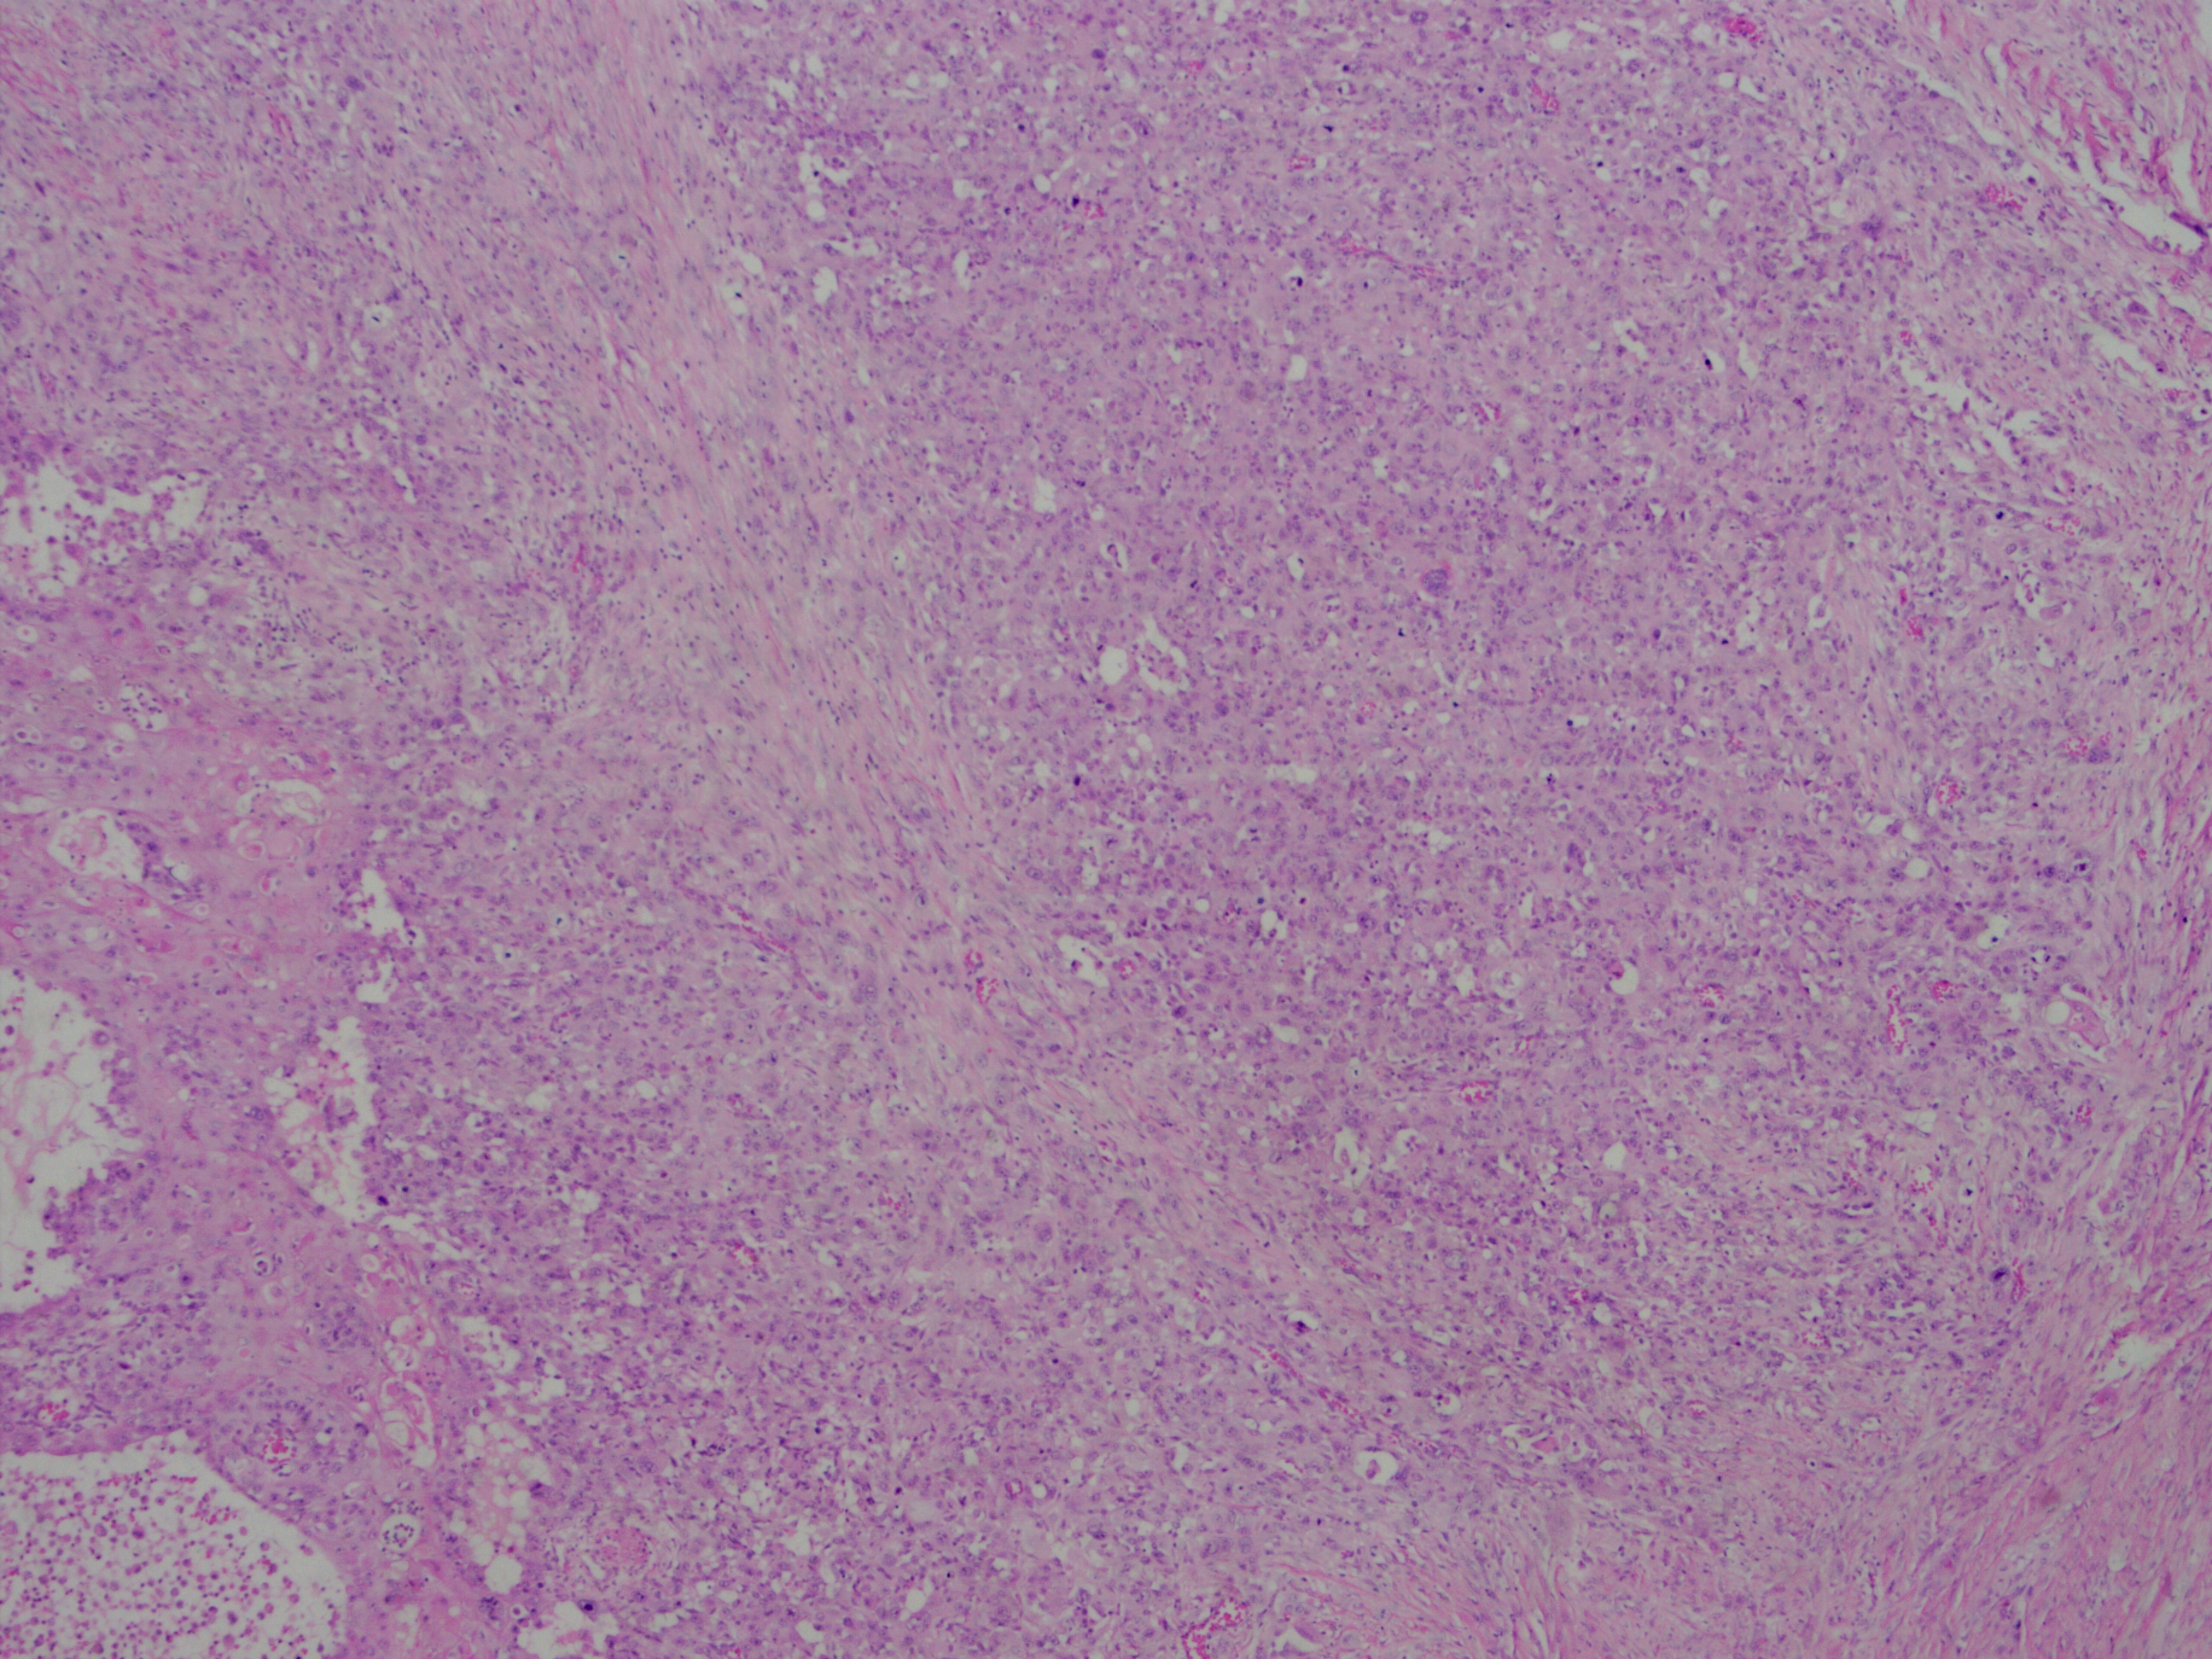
Above: original magnification ×40.
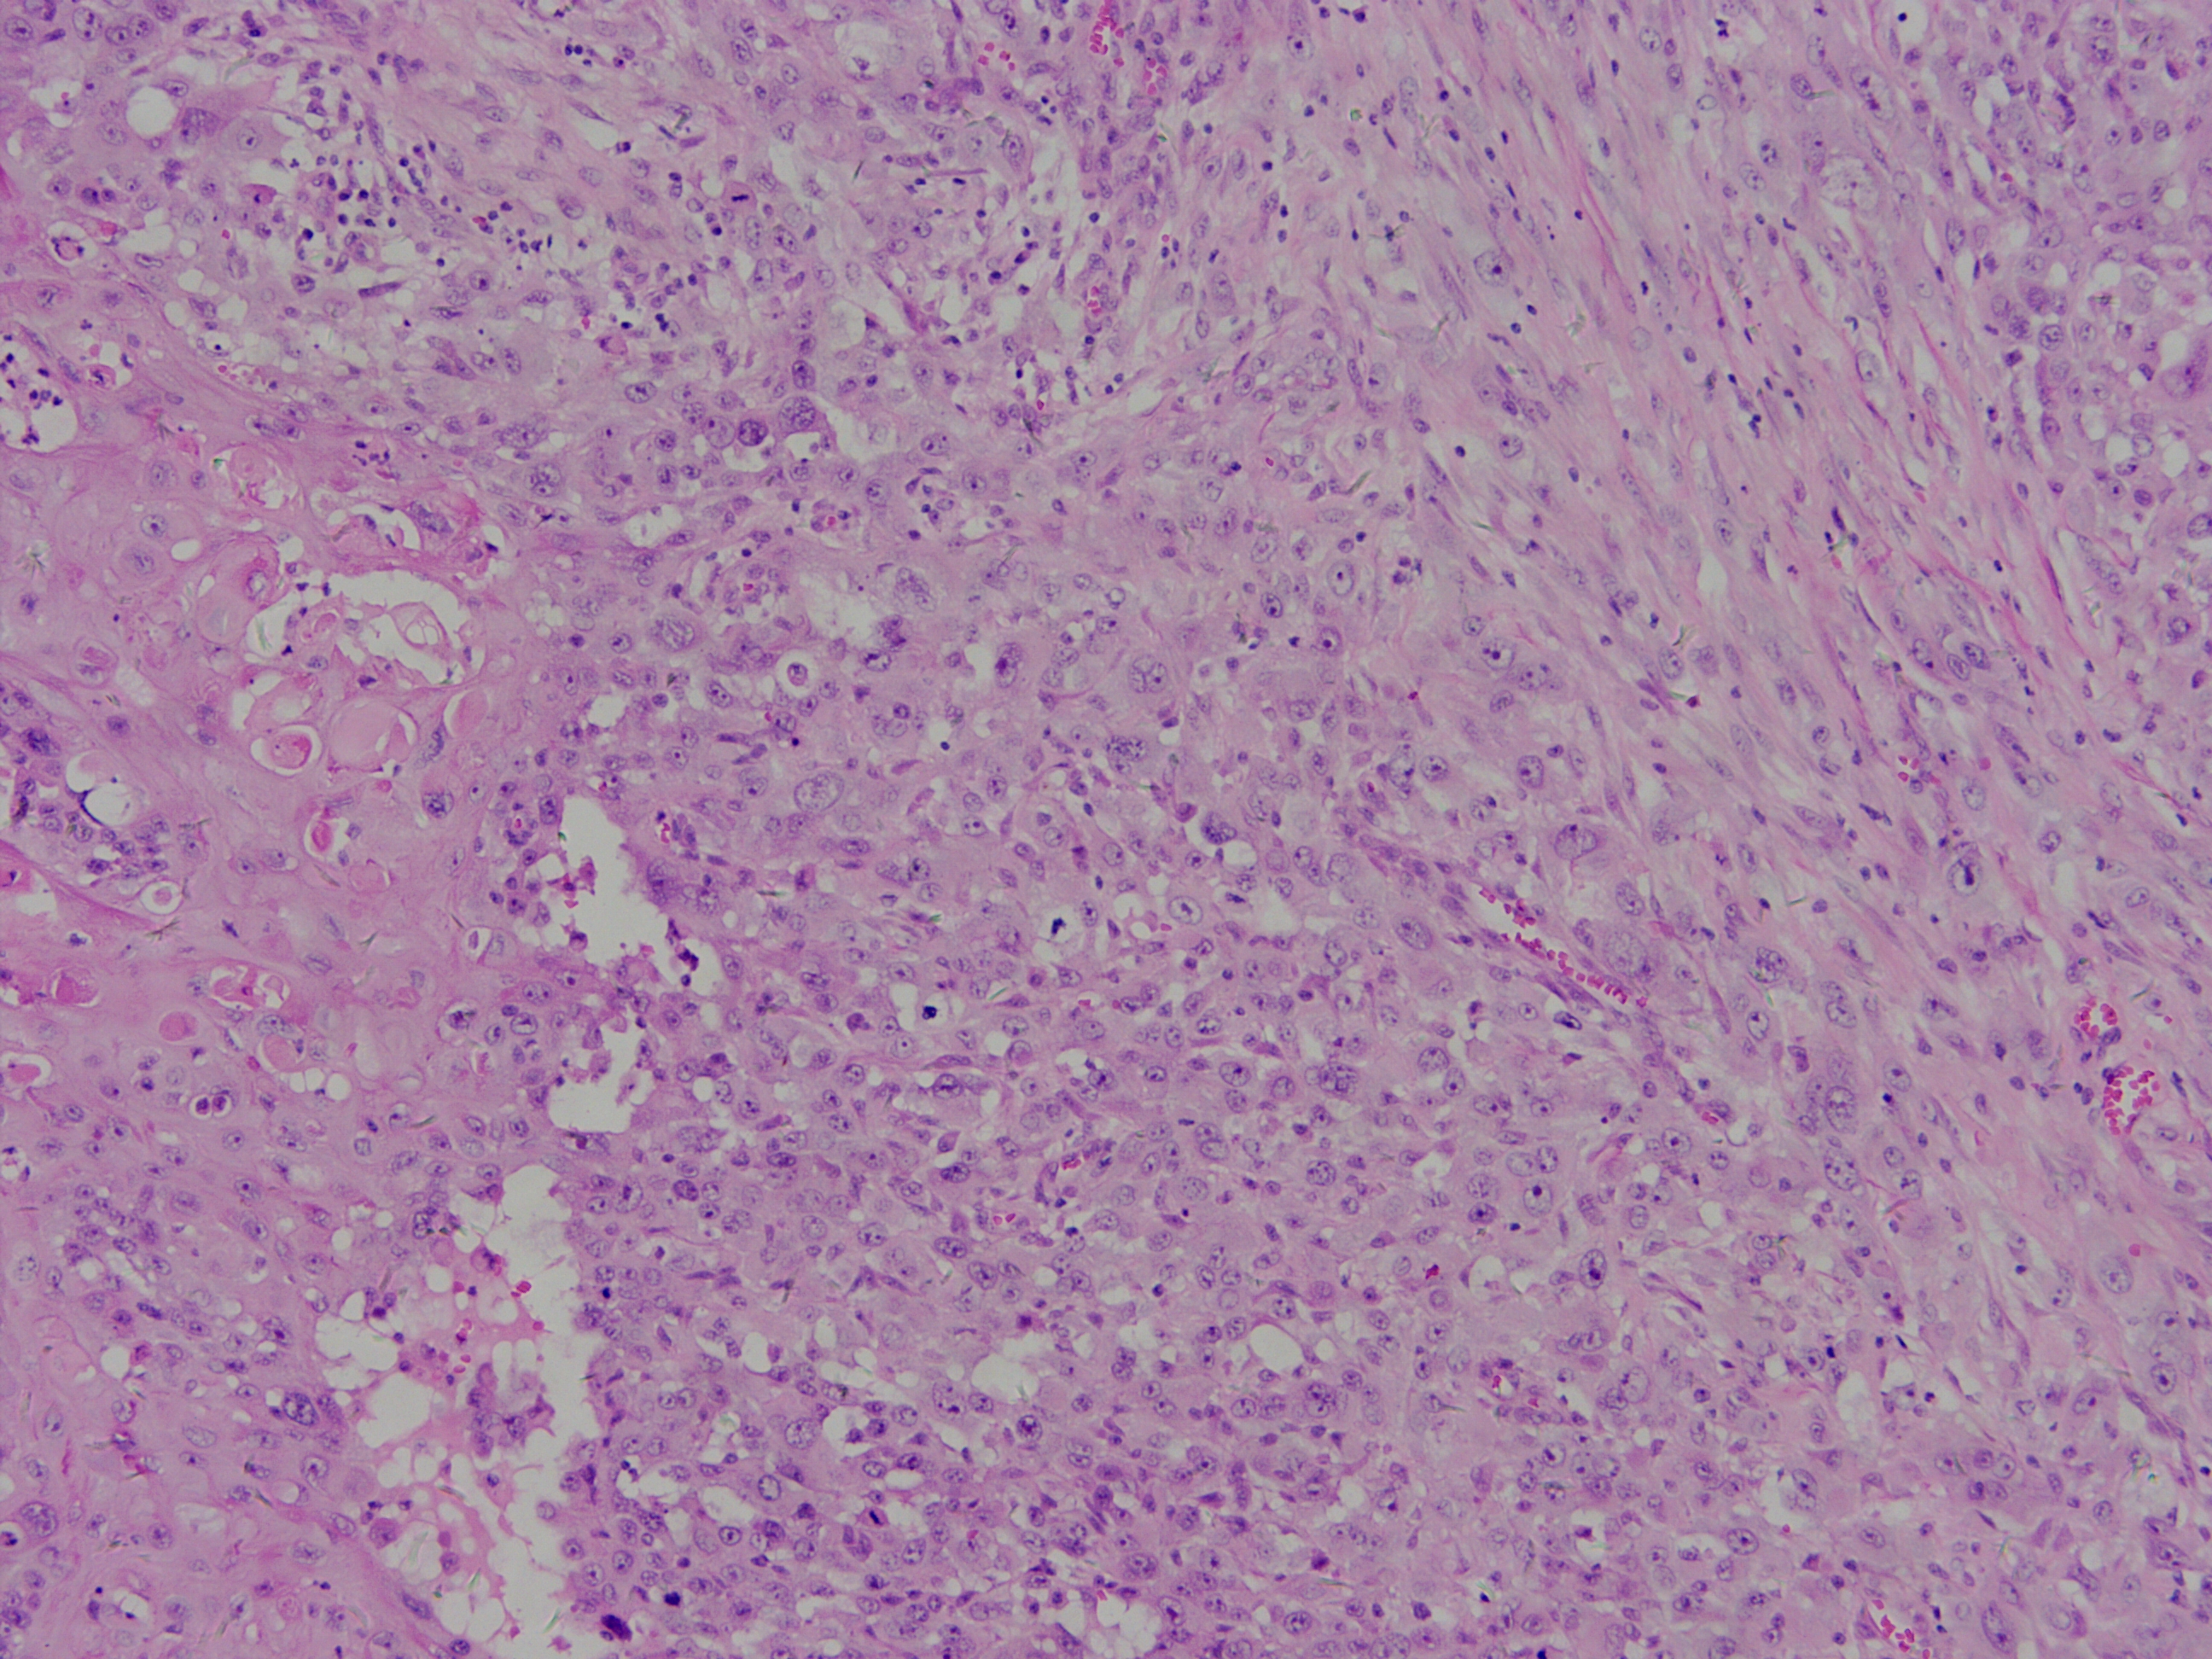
Above: original magnification ×100.
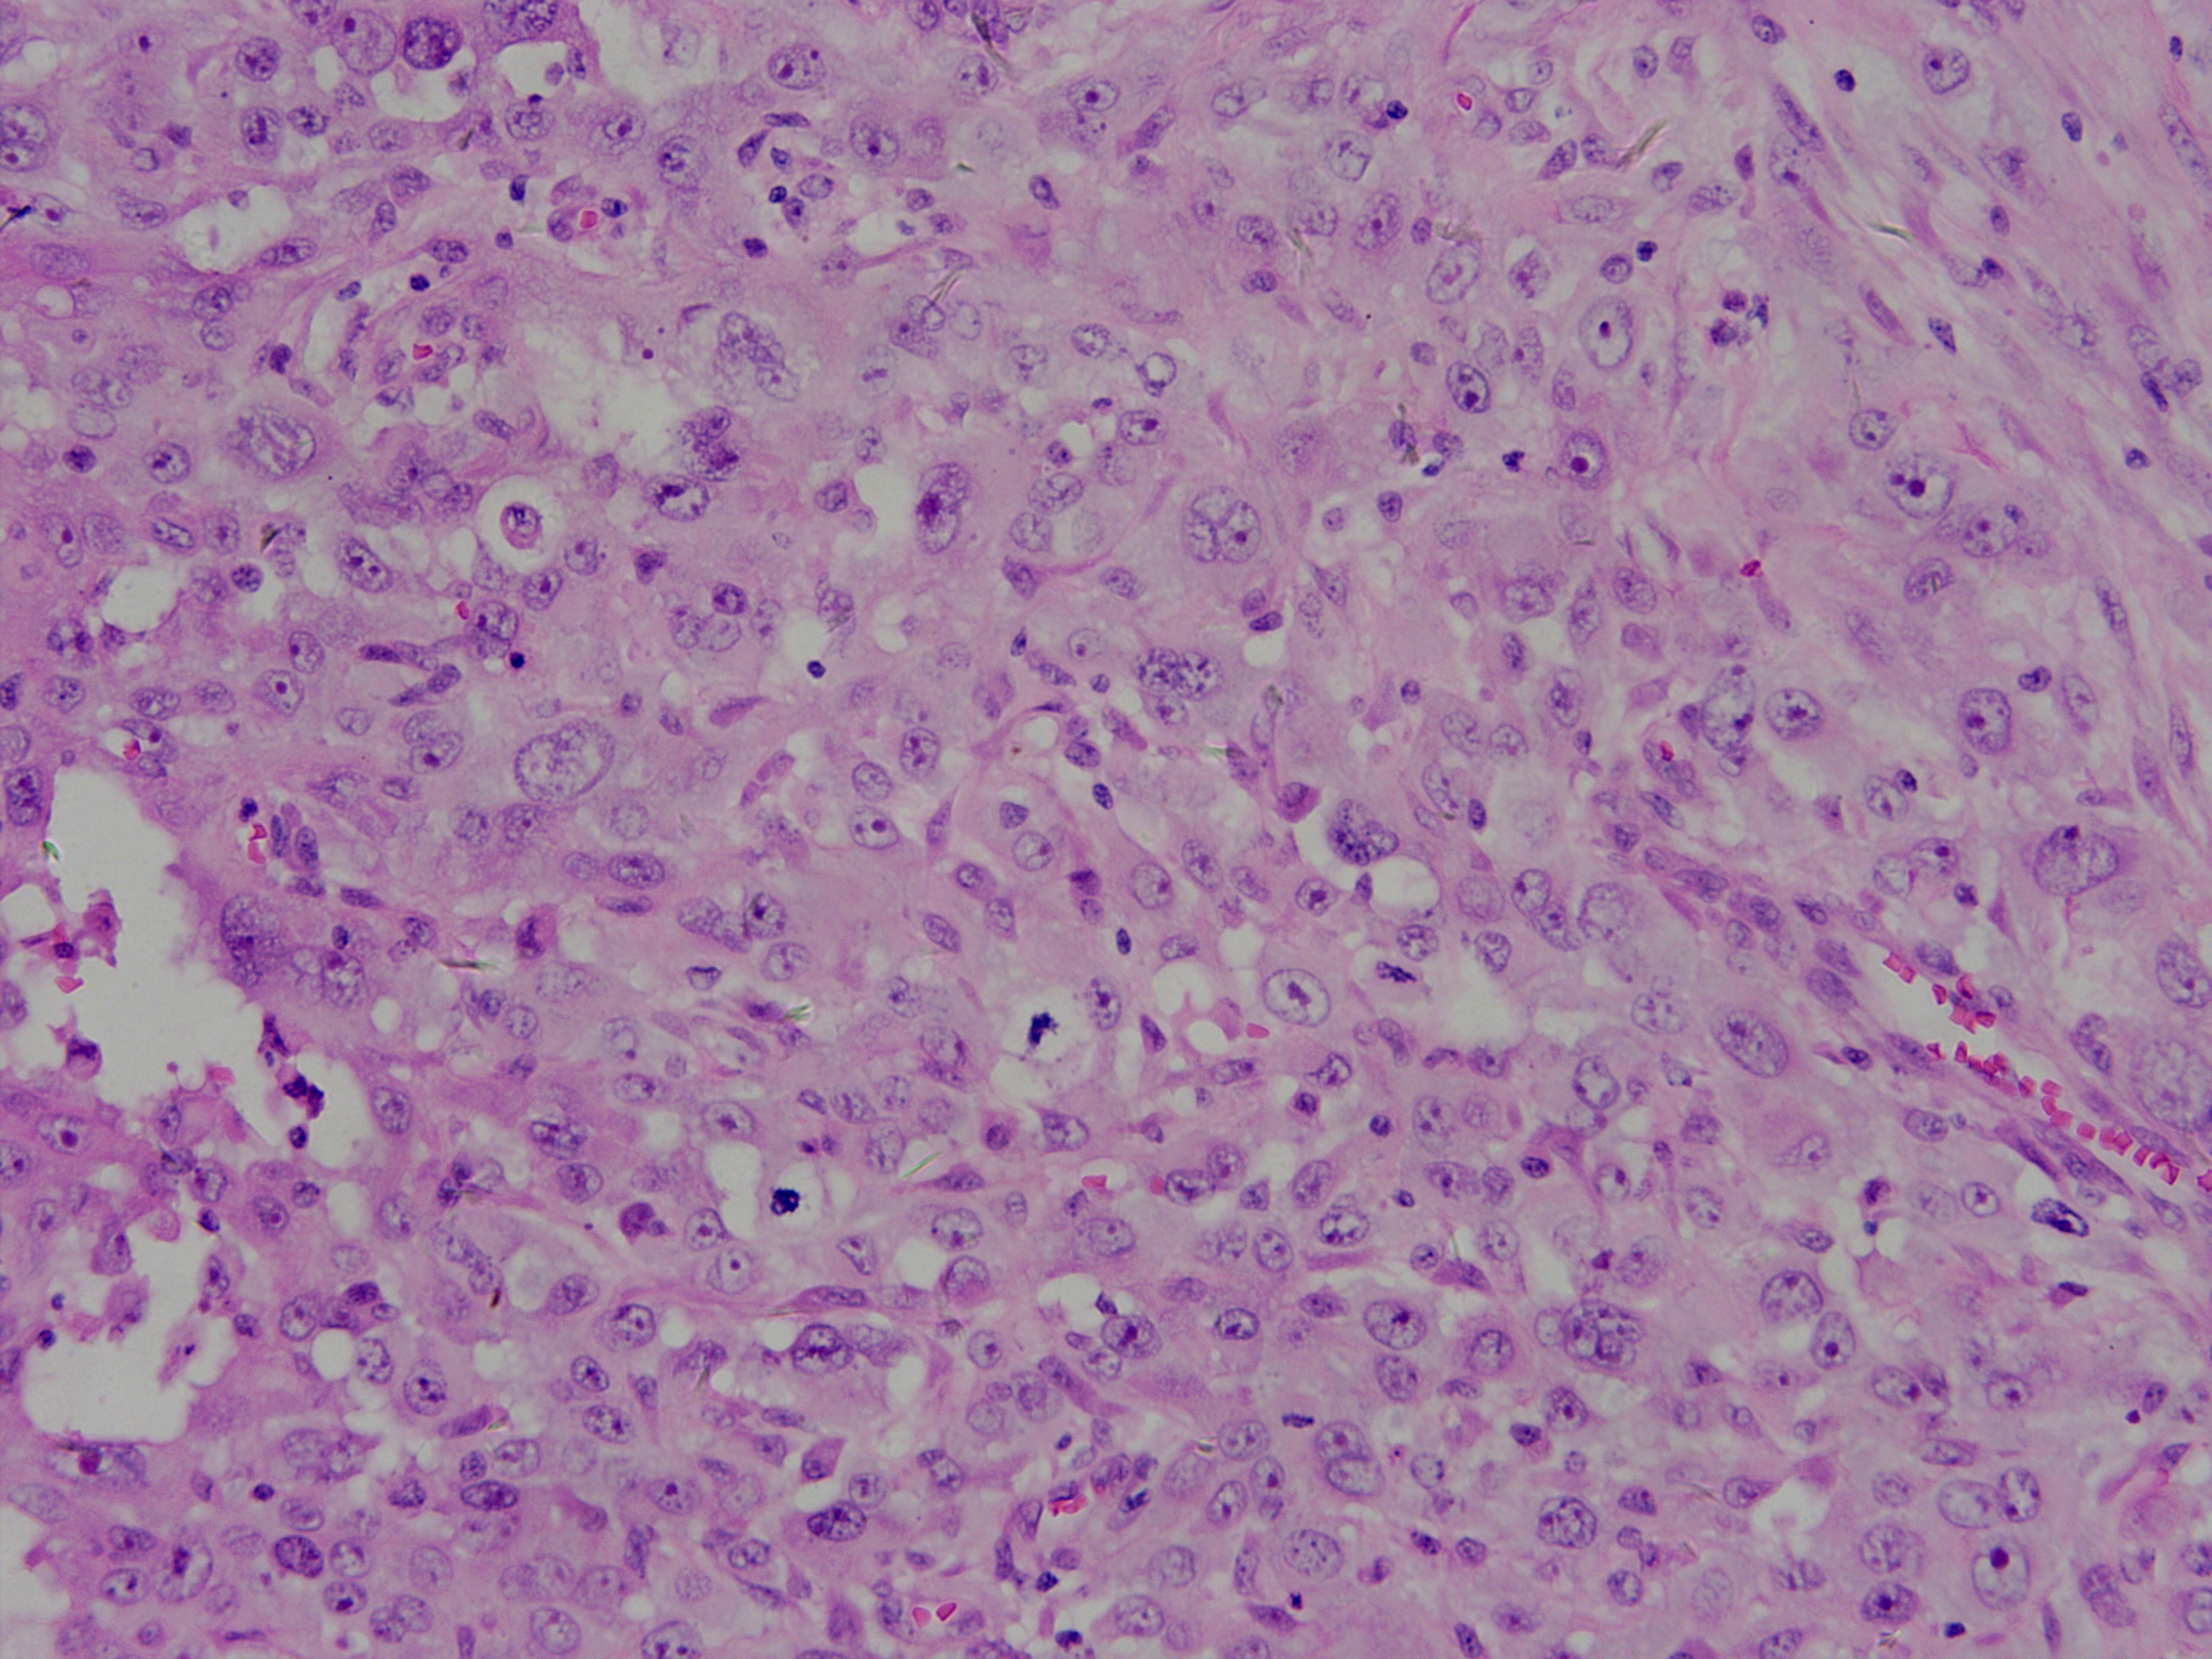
Above: original magnification ×200.
H&E-stained tissue from a patient who had surgery for a lesion of the tongue. The photos show the lesion.
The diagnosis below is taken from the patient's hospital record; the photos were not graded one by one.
The tumor was diagnosed as oral squamous cell carcinoma, poorly differentiated.